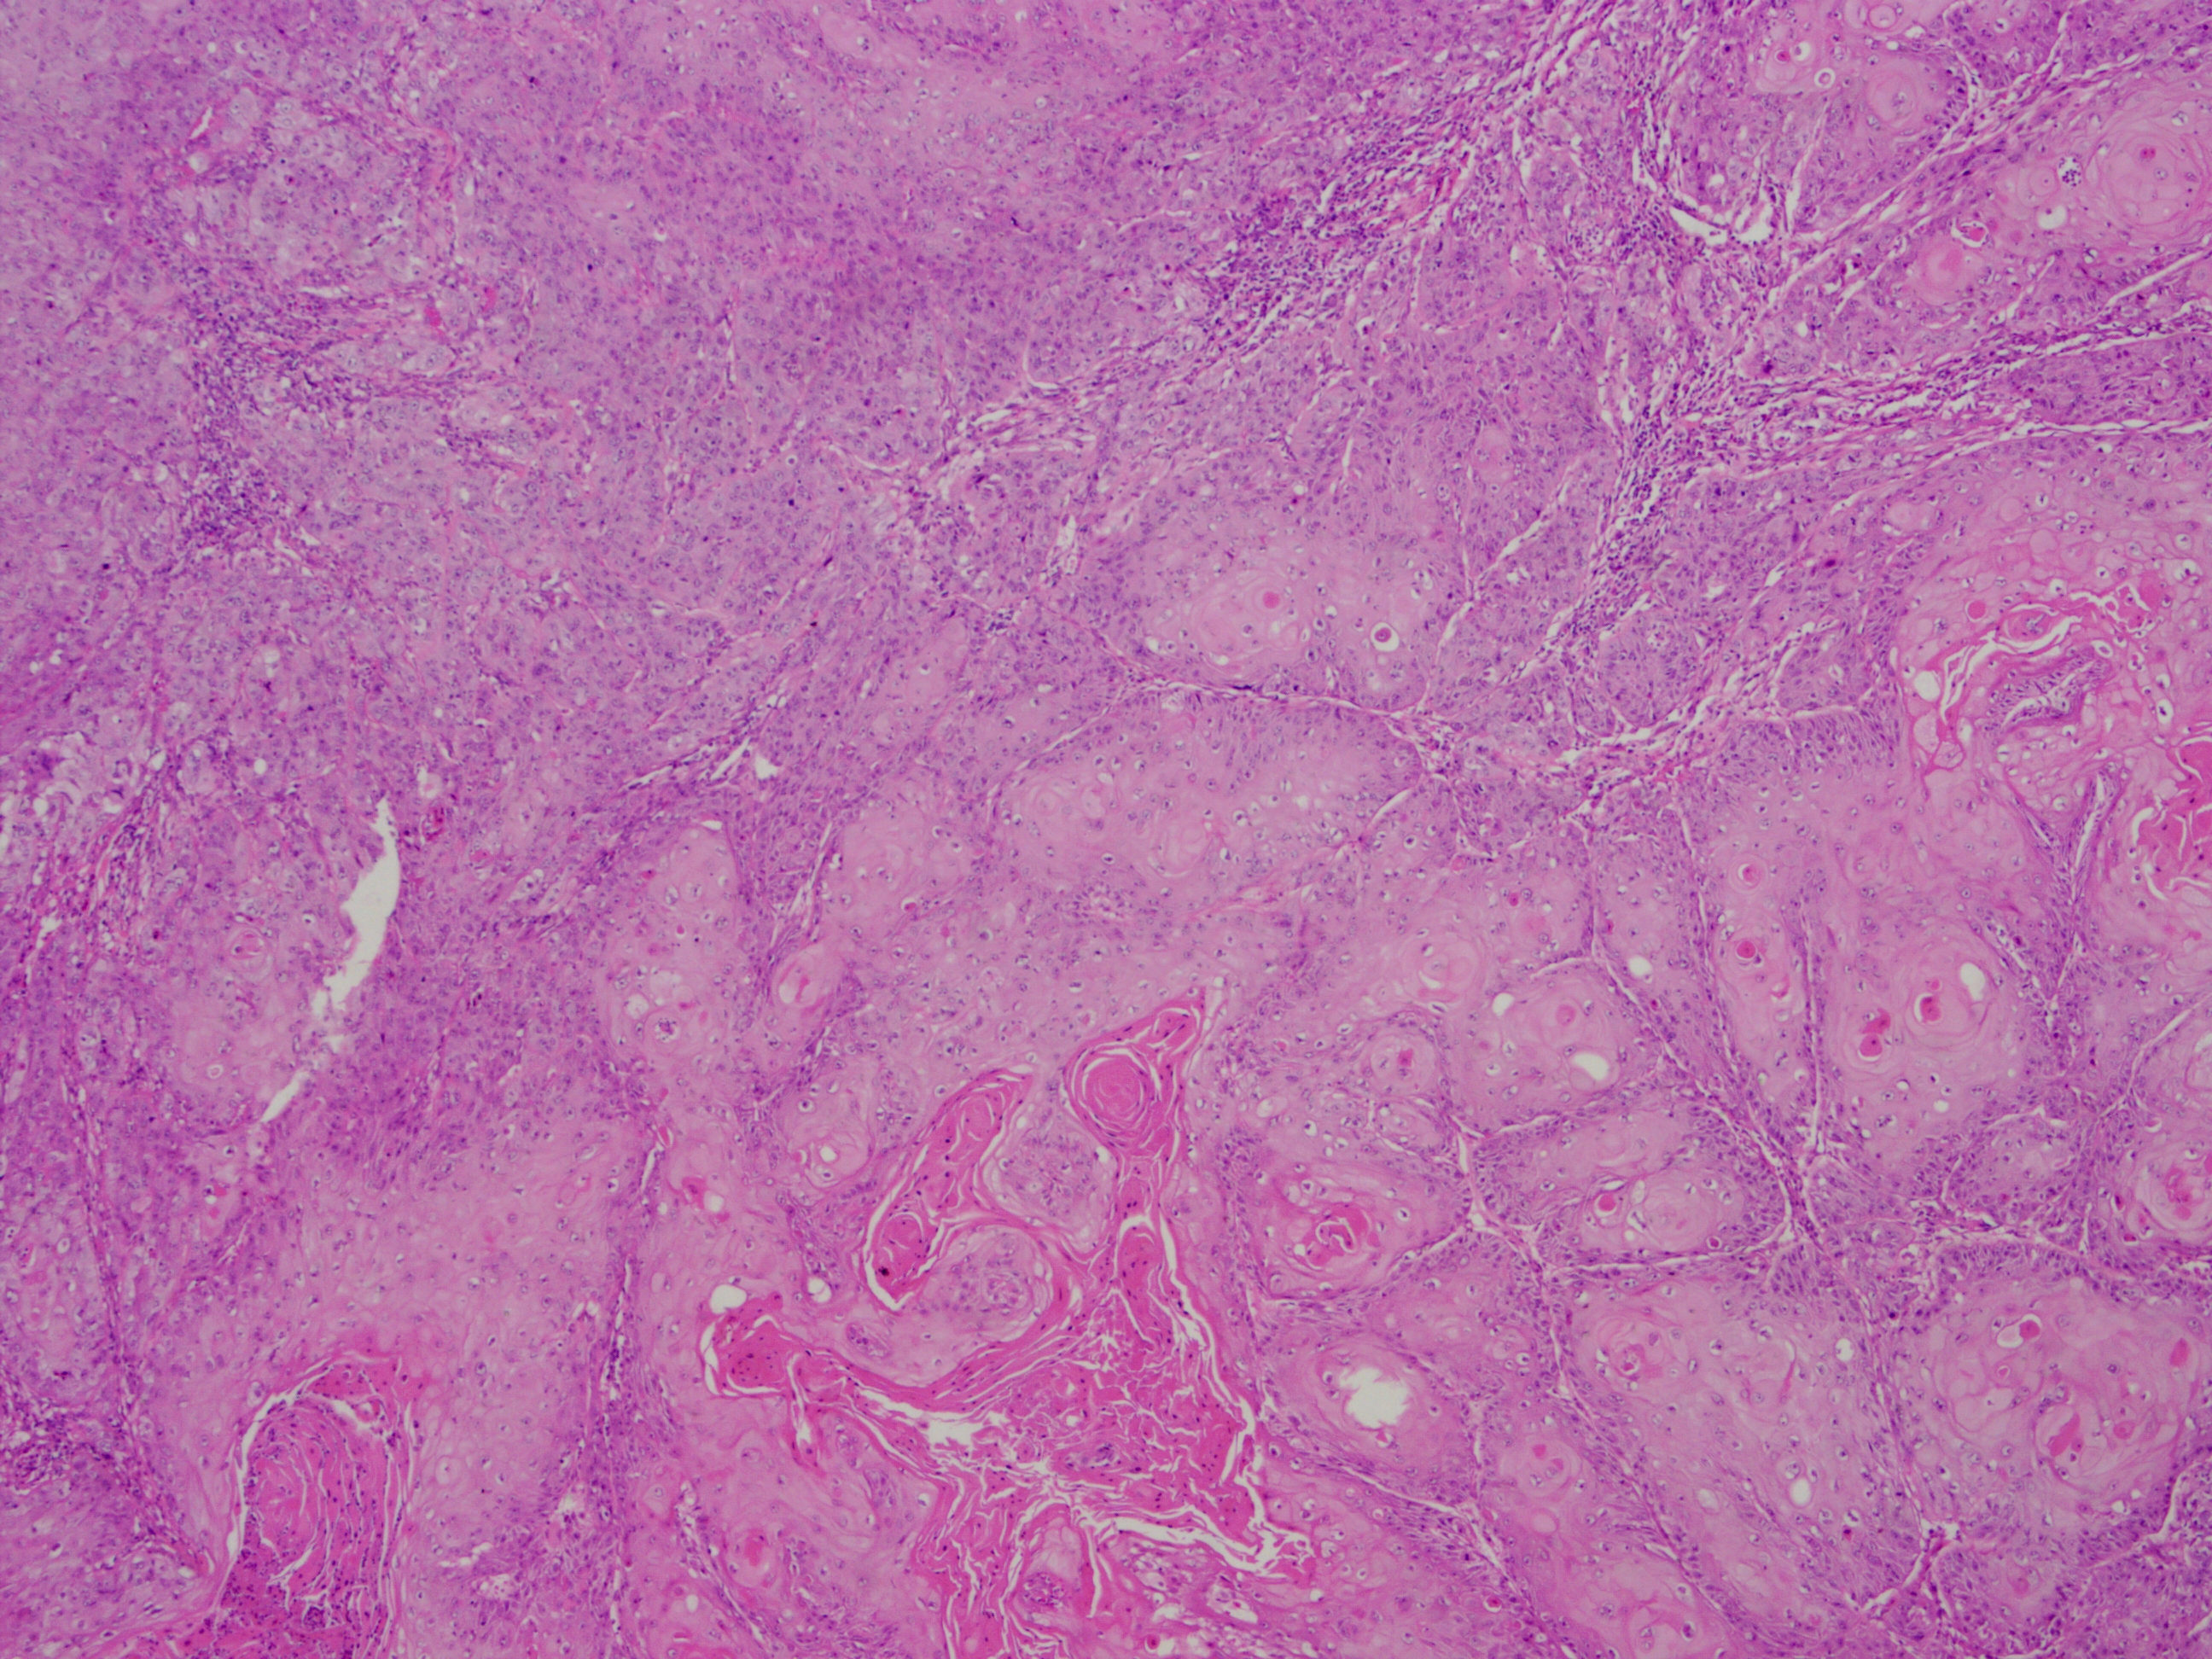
View 1: original magnification ×40.
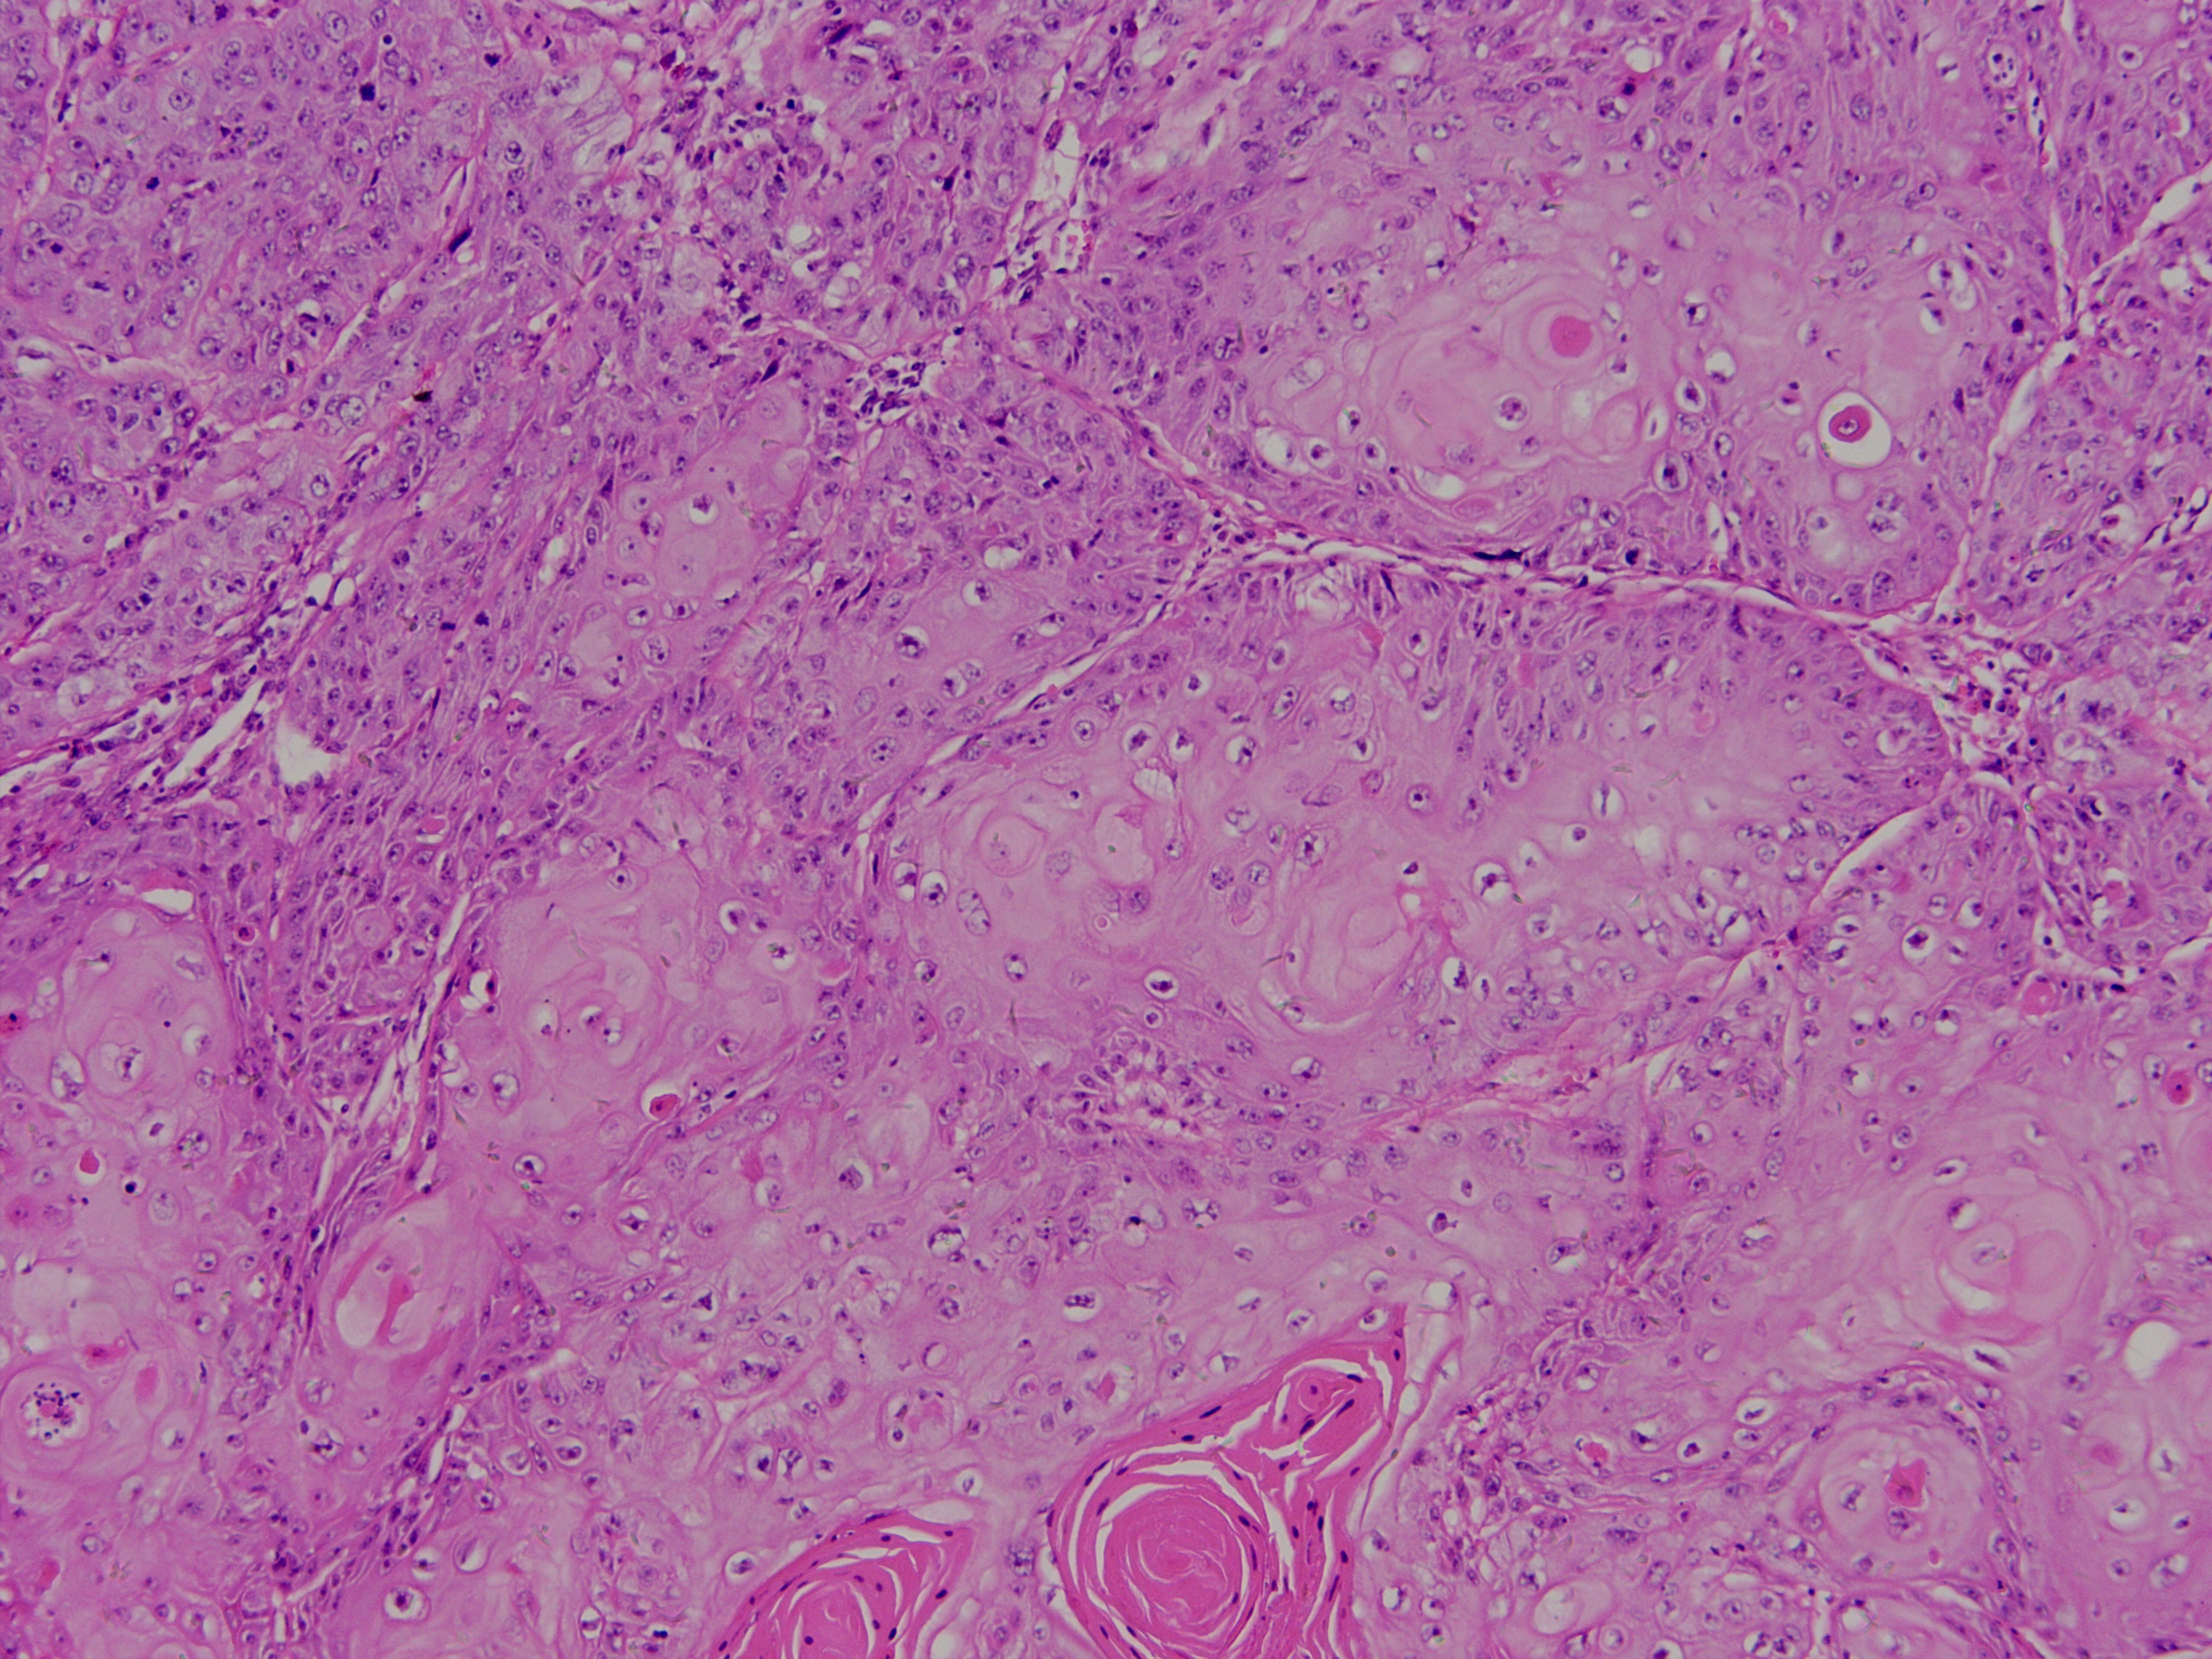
View 2: original magnification ×100.
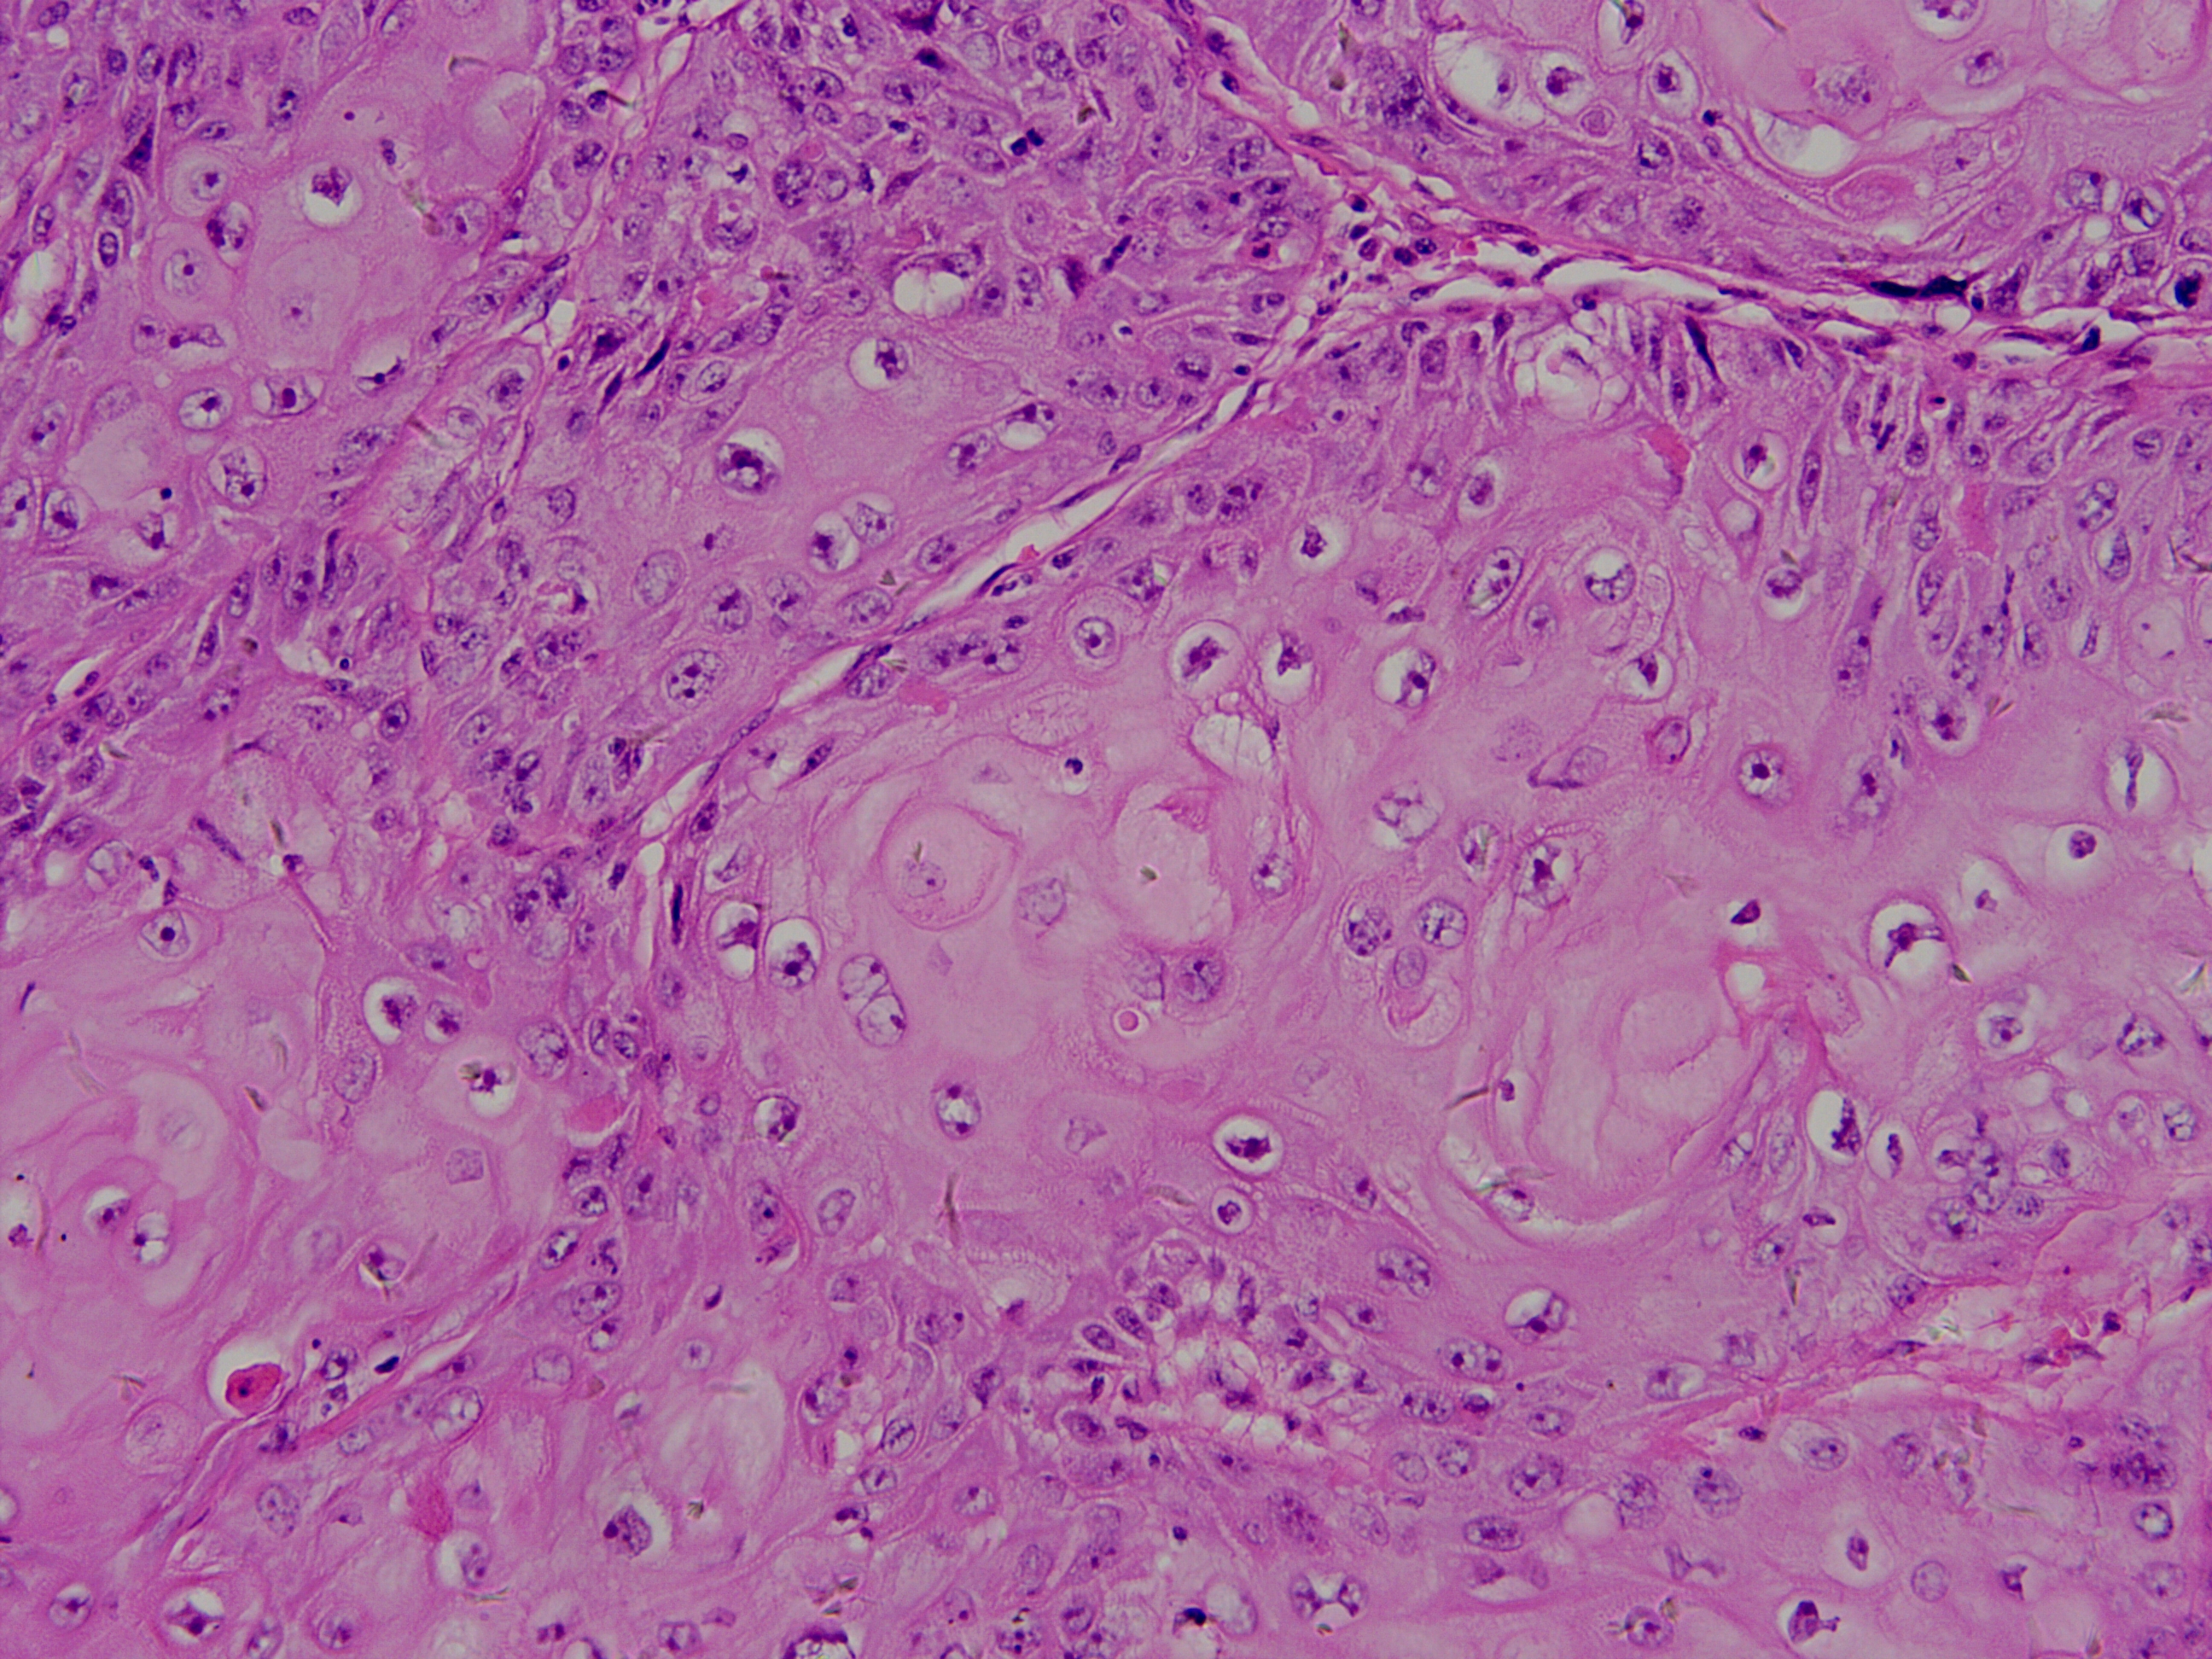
View 3: original magnification ×200.
Paraffin section from the tongue, H&E: three views of one area from the tumor.
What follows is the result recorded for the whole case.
The patient's tumor was reported as moderately differentiated oral squamous cell carcinoma.